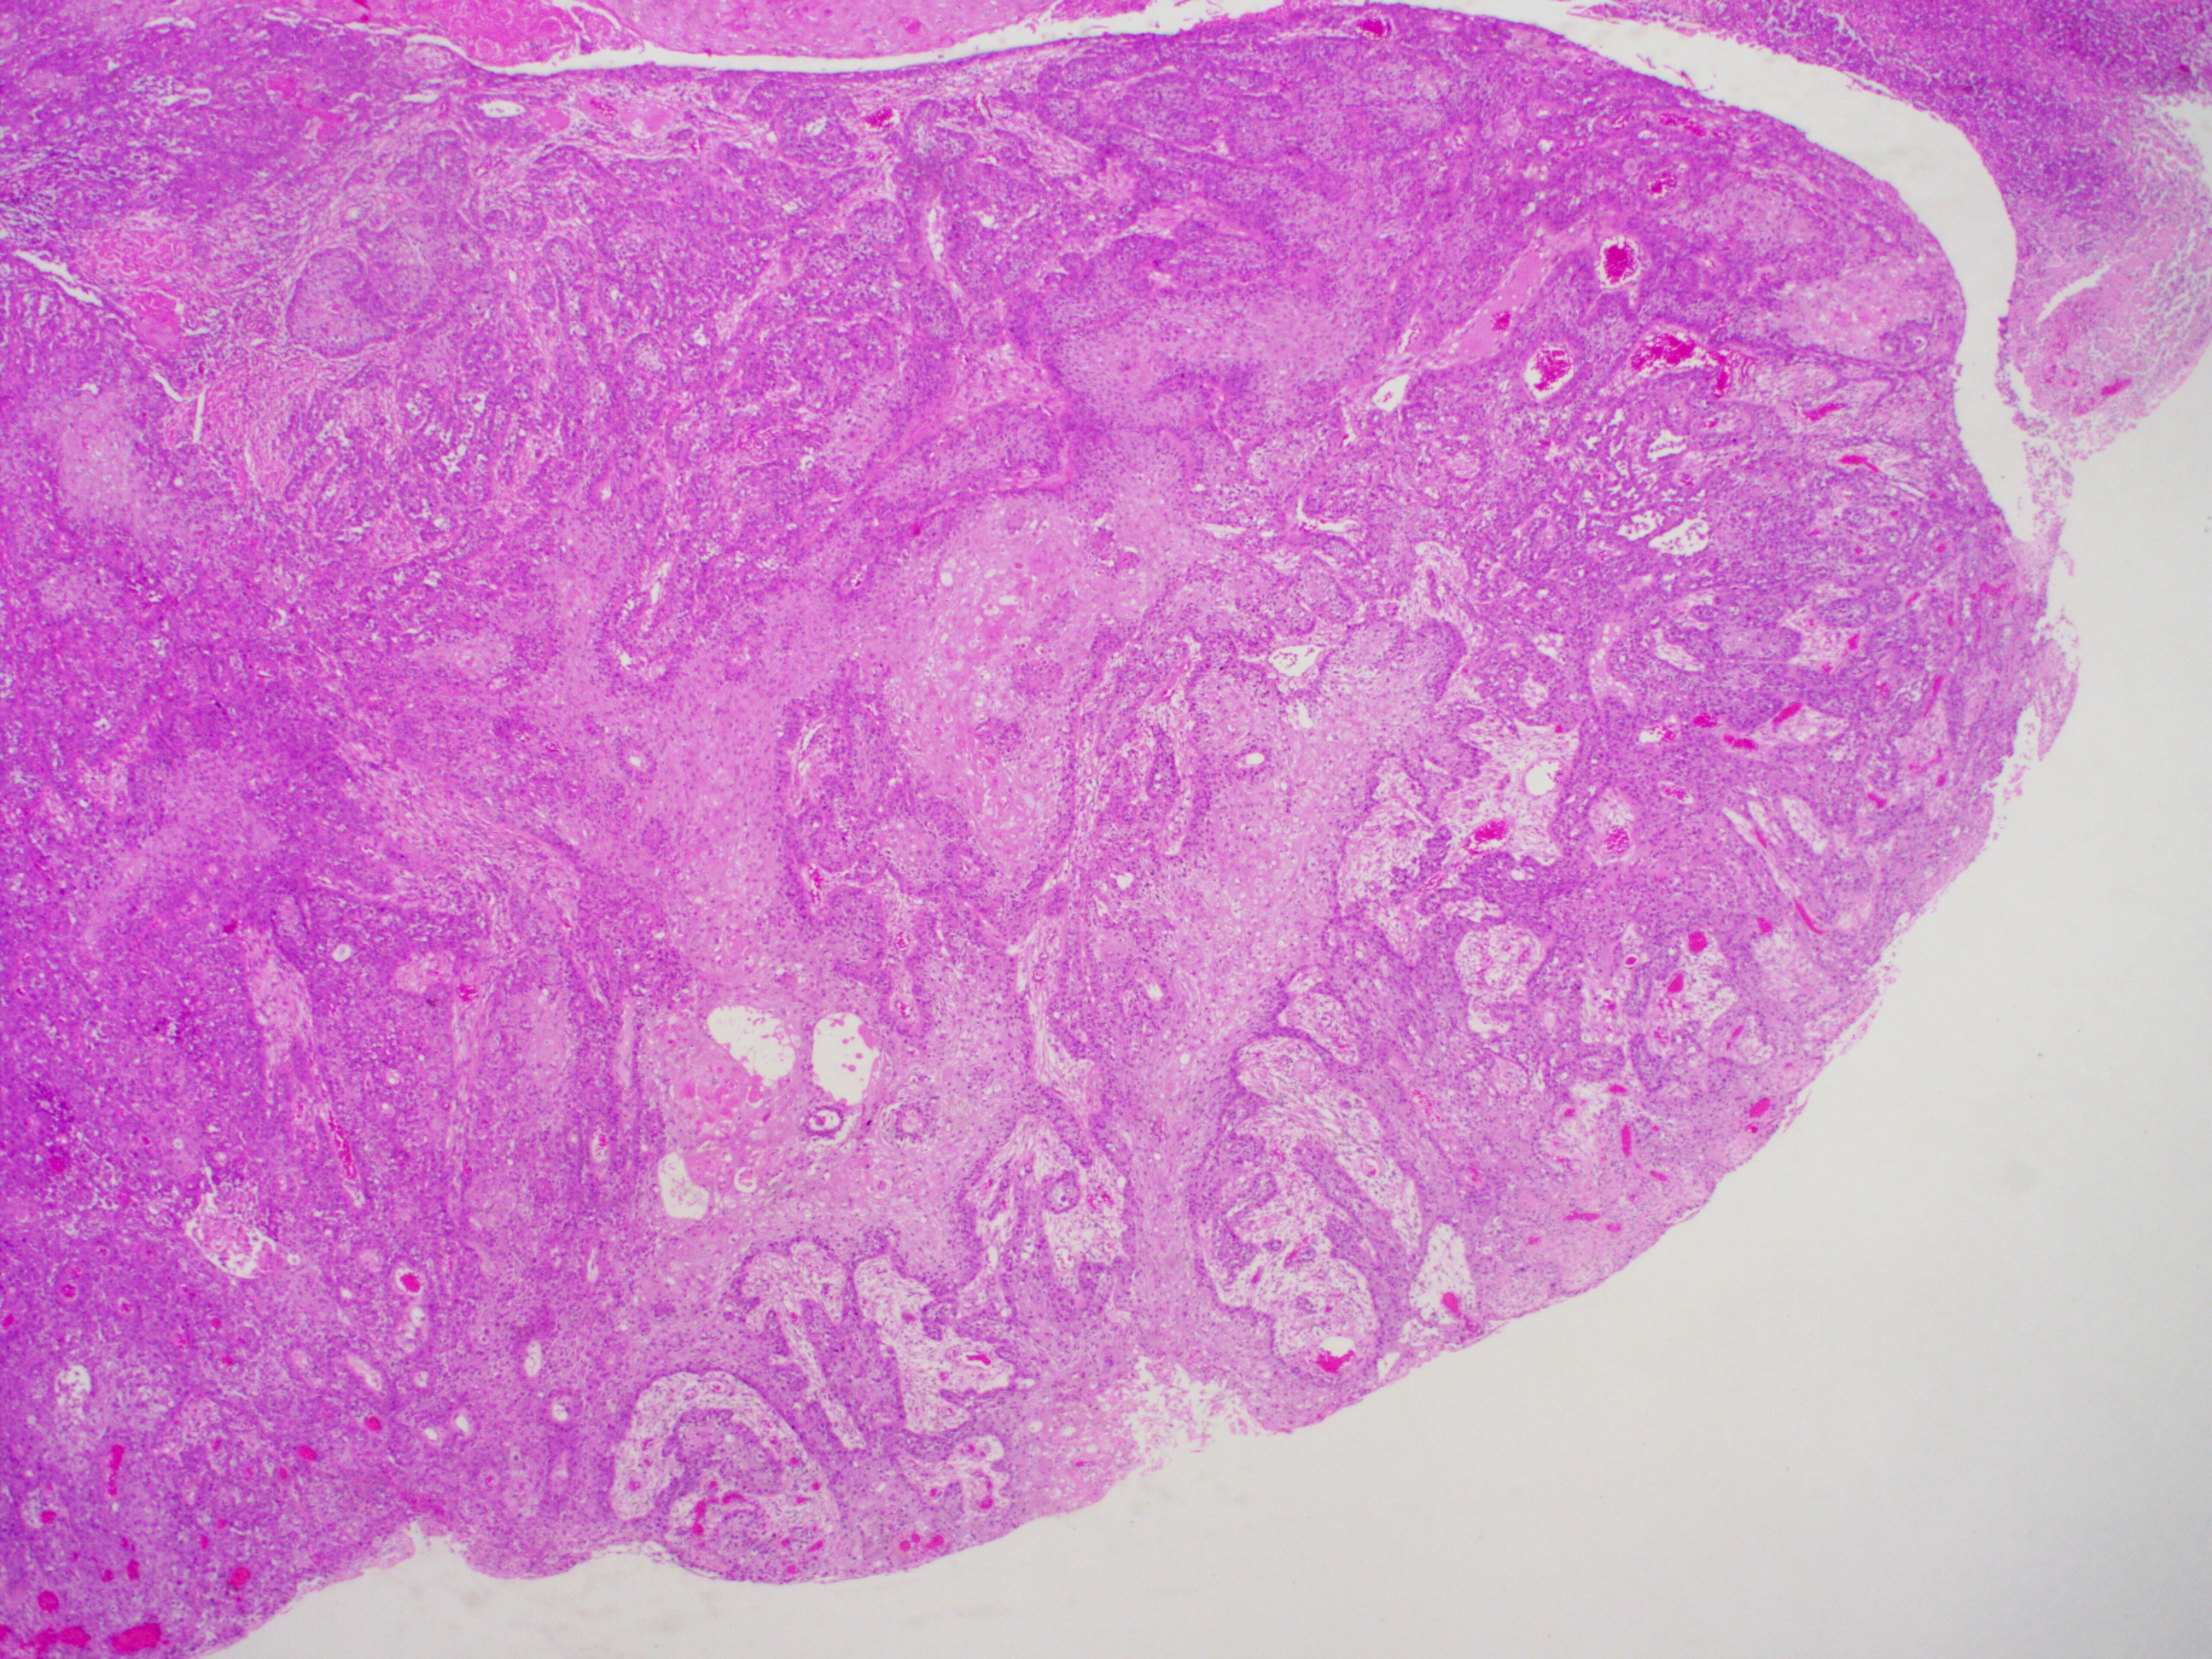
Figure 1. H&E, original magnification ×20.
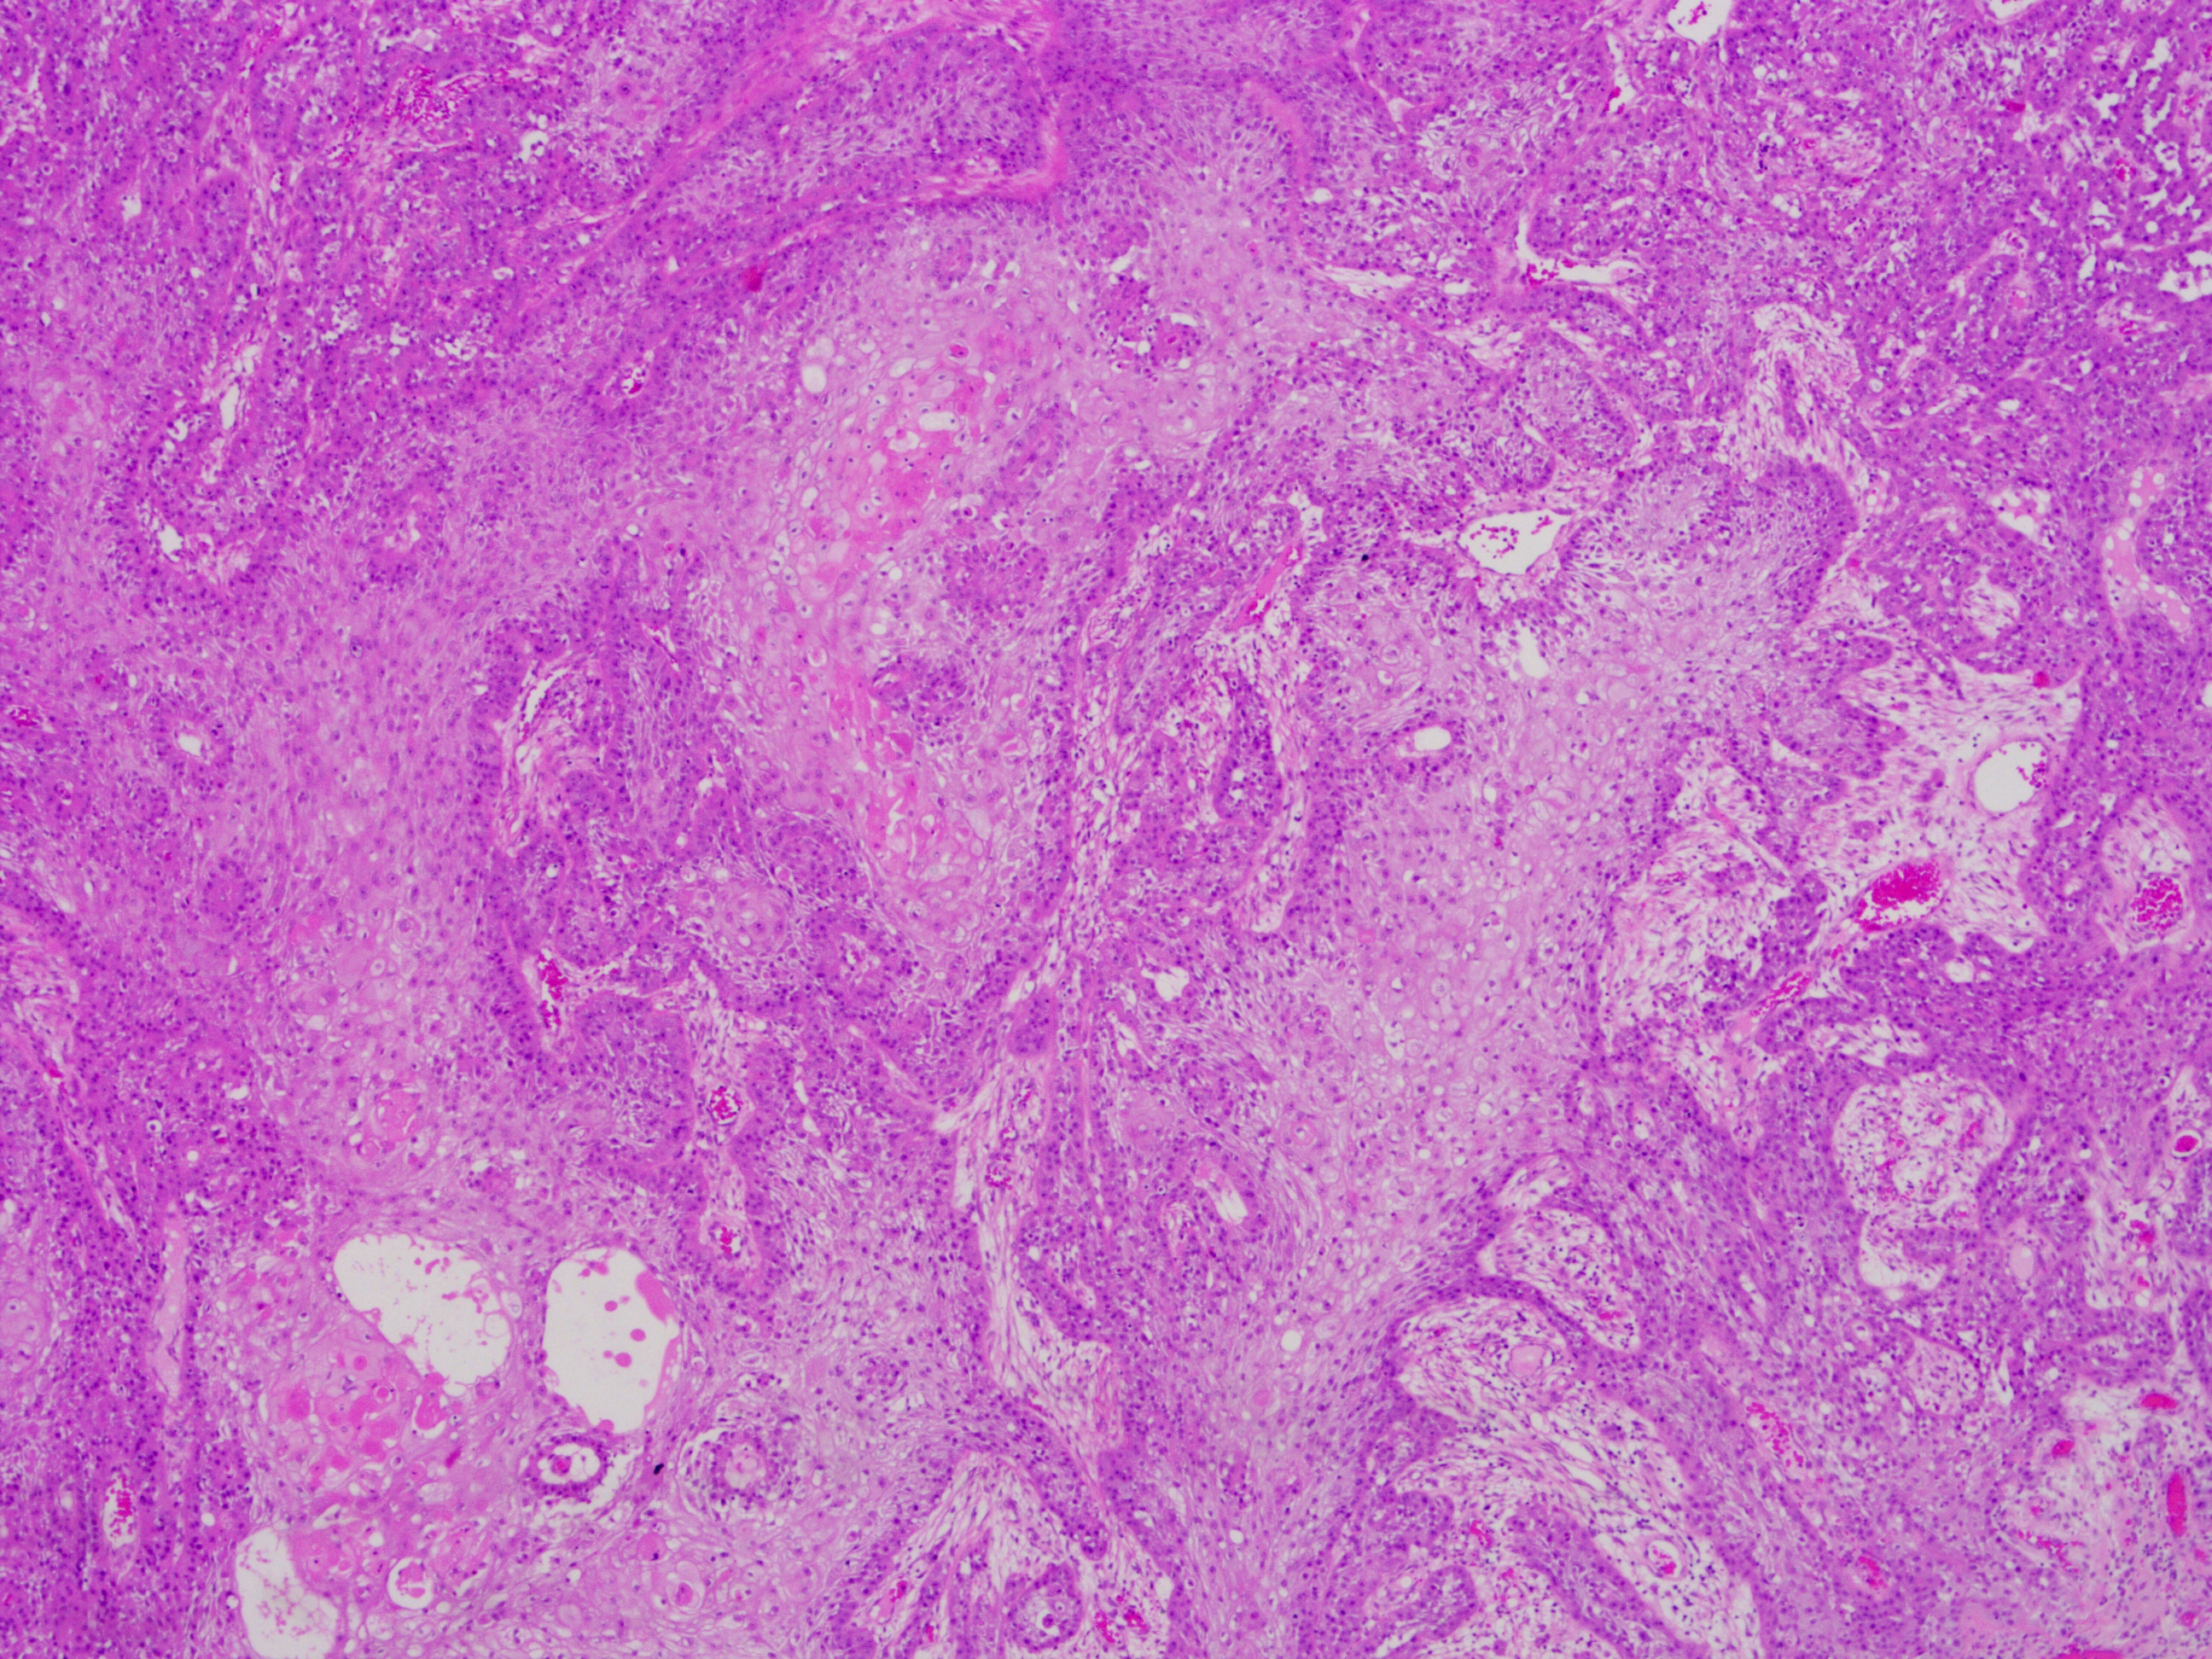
Figure 2. H&E, original magnification ×40.
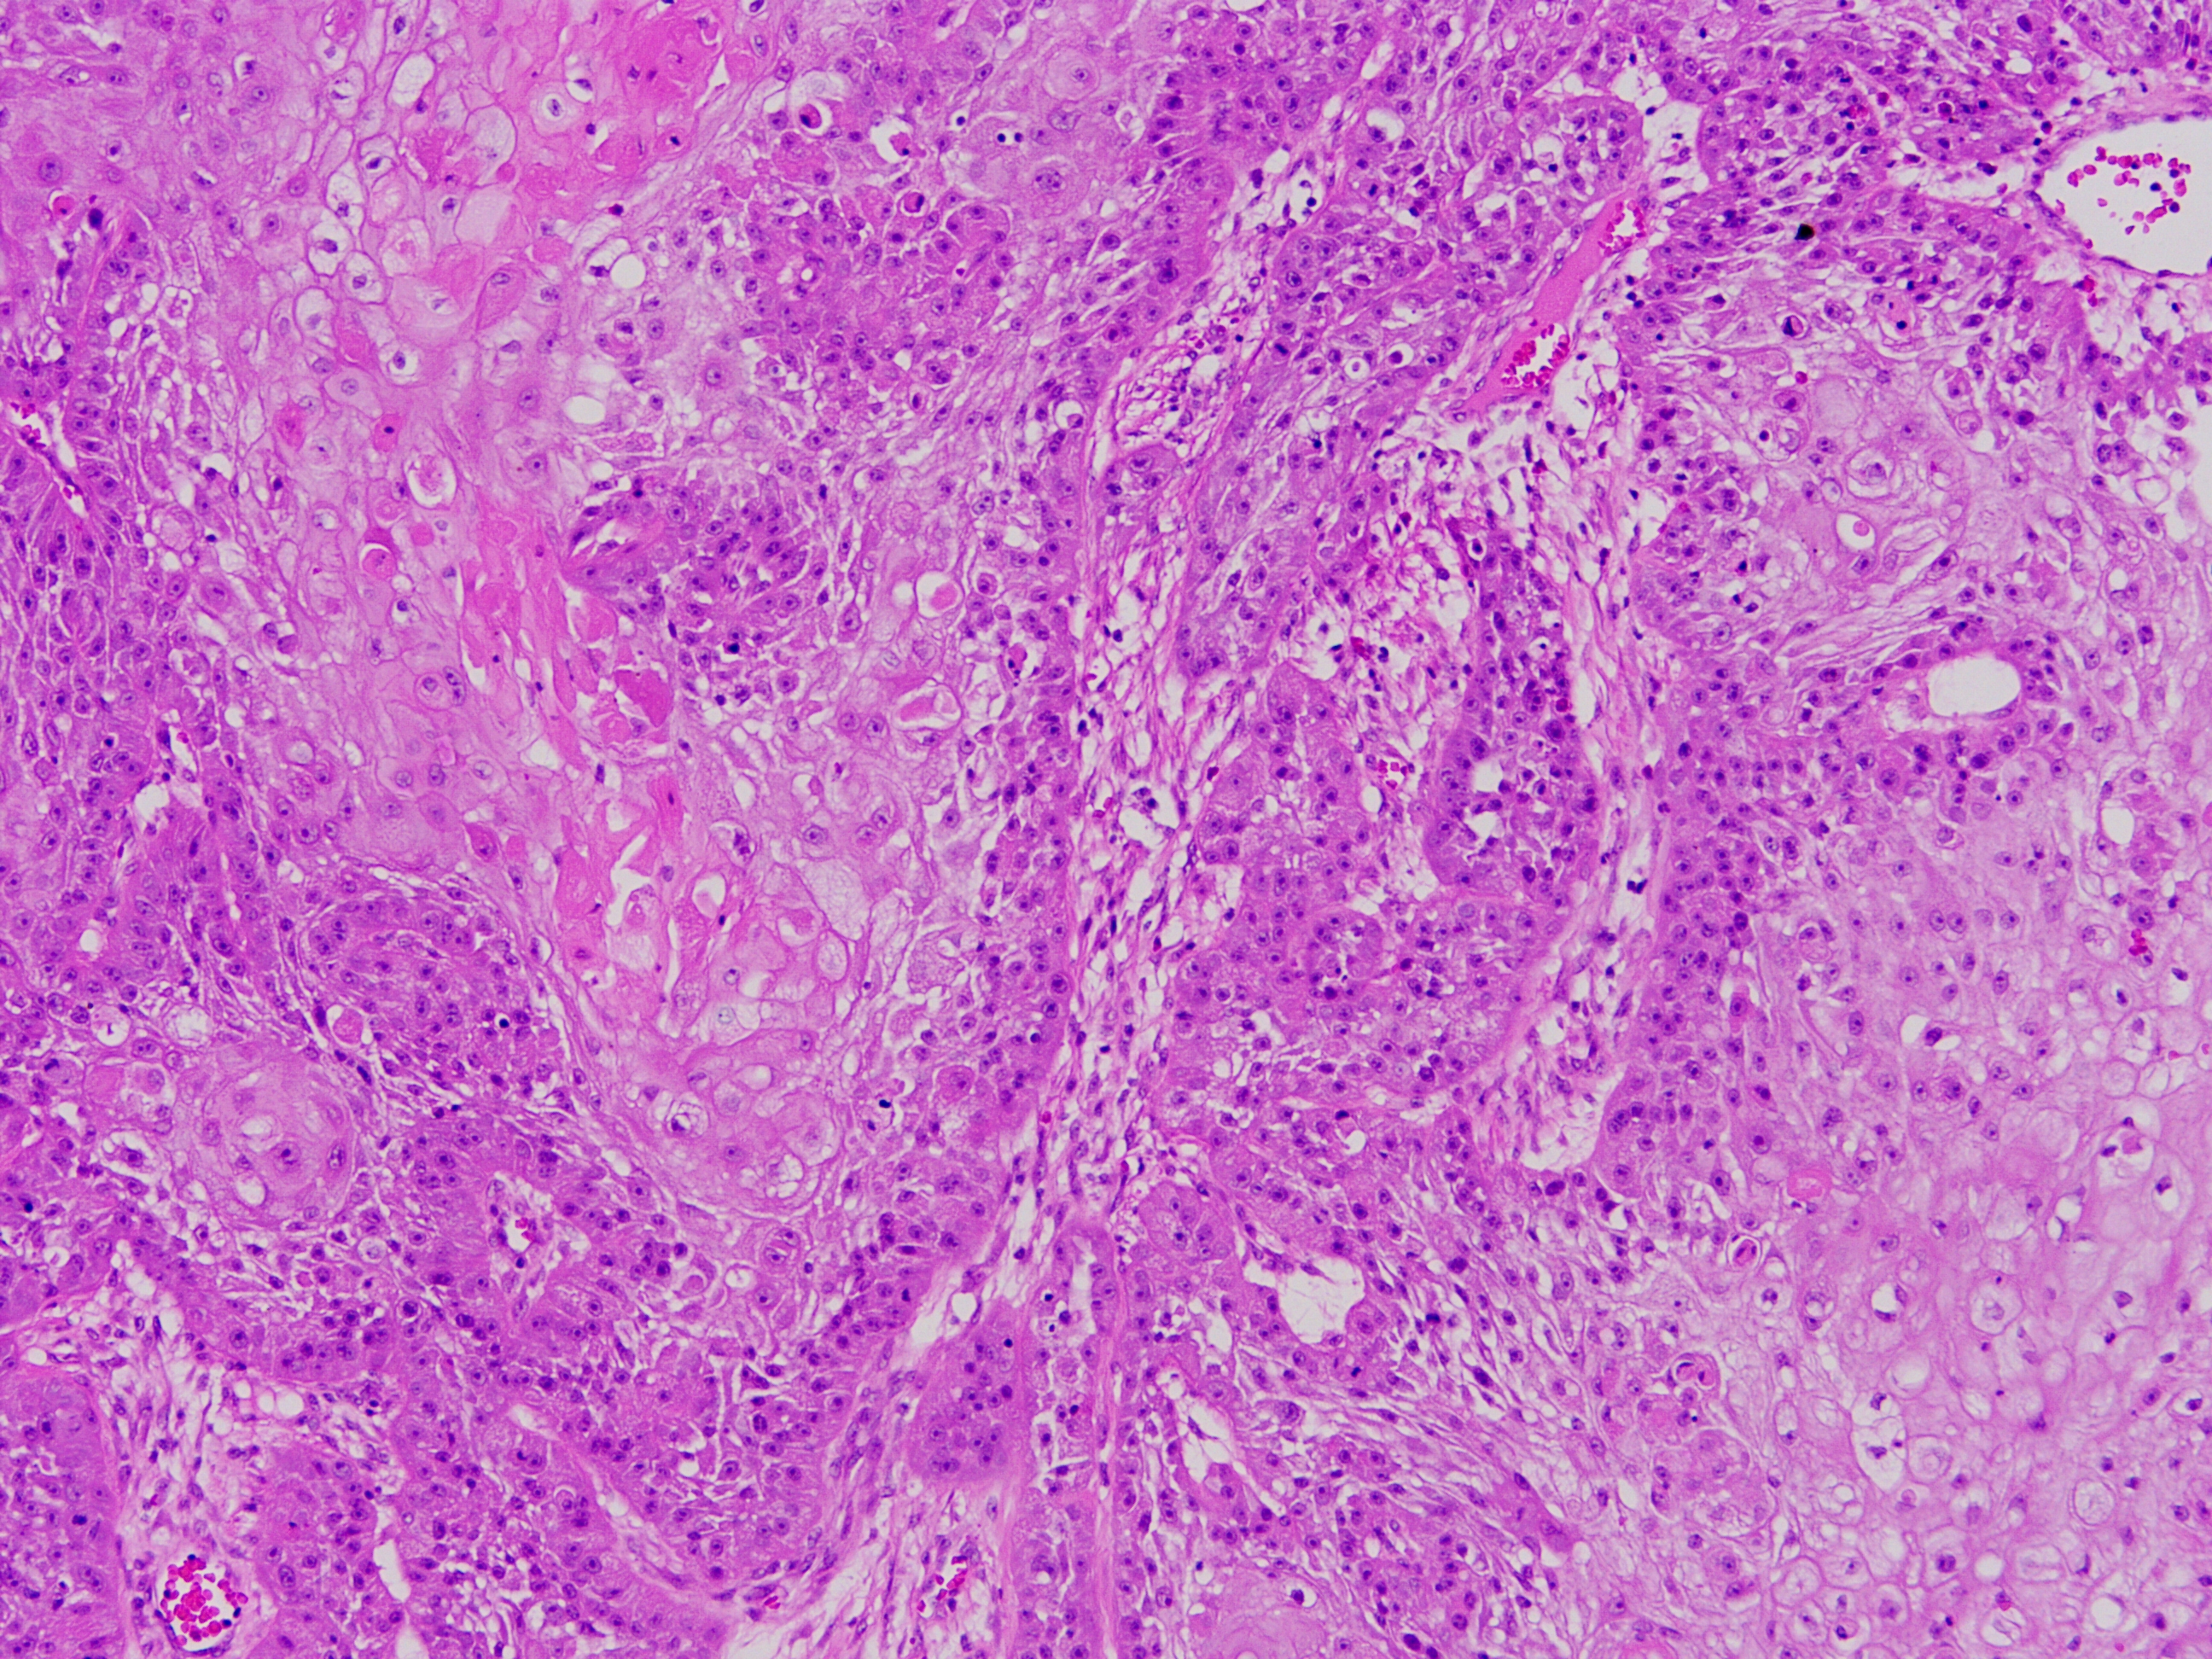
Figure 3. H&E, original magnification ×100.
H&E-stained tissue from a patient who had surgery for a lesion of the tongue. The photos show the central part of the tumor.
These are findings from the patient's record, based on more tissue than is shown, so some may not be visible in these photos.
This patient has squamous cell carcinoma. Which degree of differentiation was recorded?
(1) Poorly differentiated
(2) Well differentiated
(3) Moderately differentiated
Answer: (1) Poorly differentiated.
The patient's record lists metastasis to head and neck lymph nodes. The record shows no perineural invasion or intravascular tumor emboli. The surgical margin was clear of tumor.